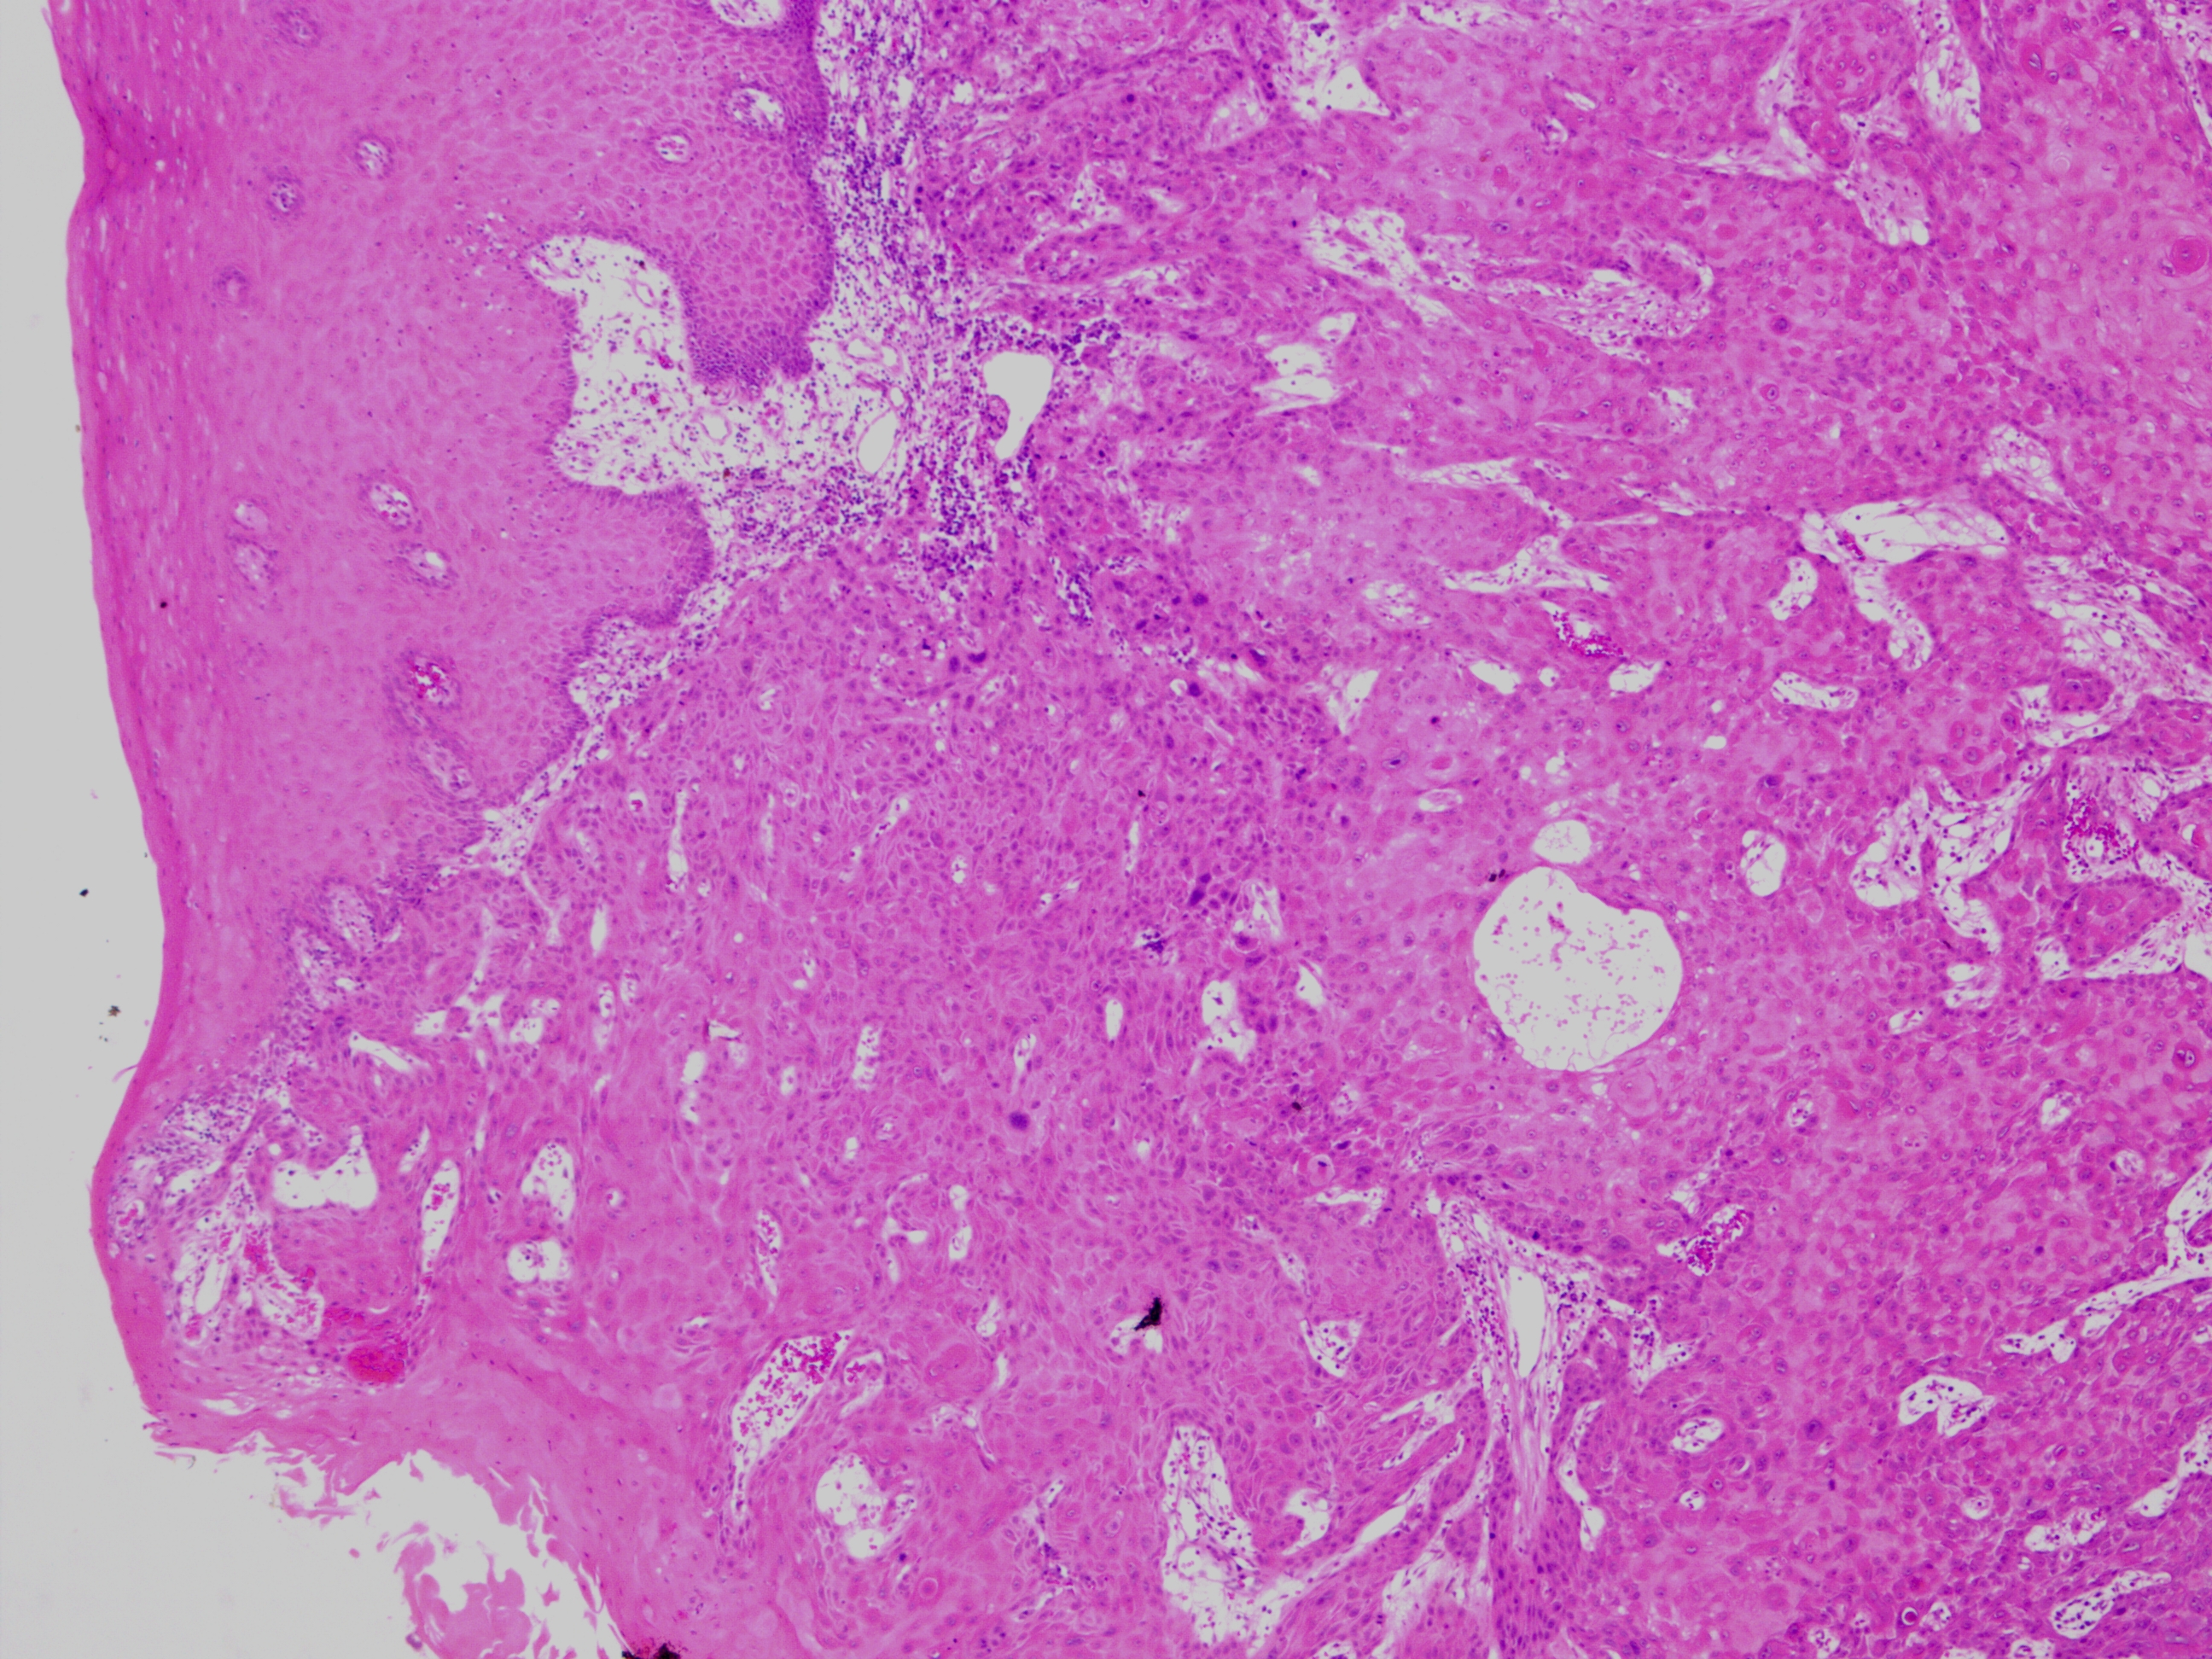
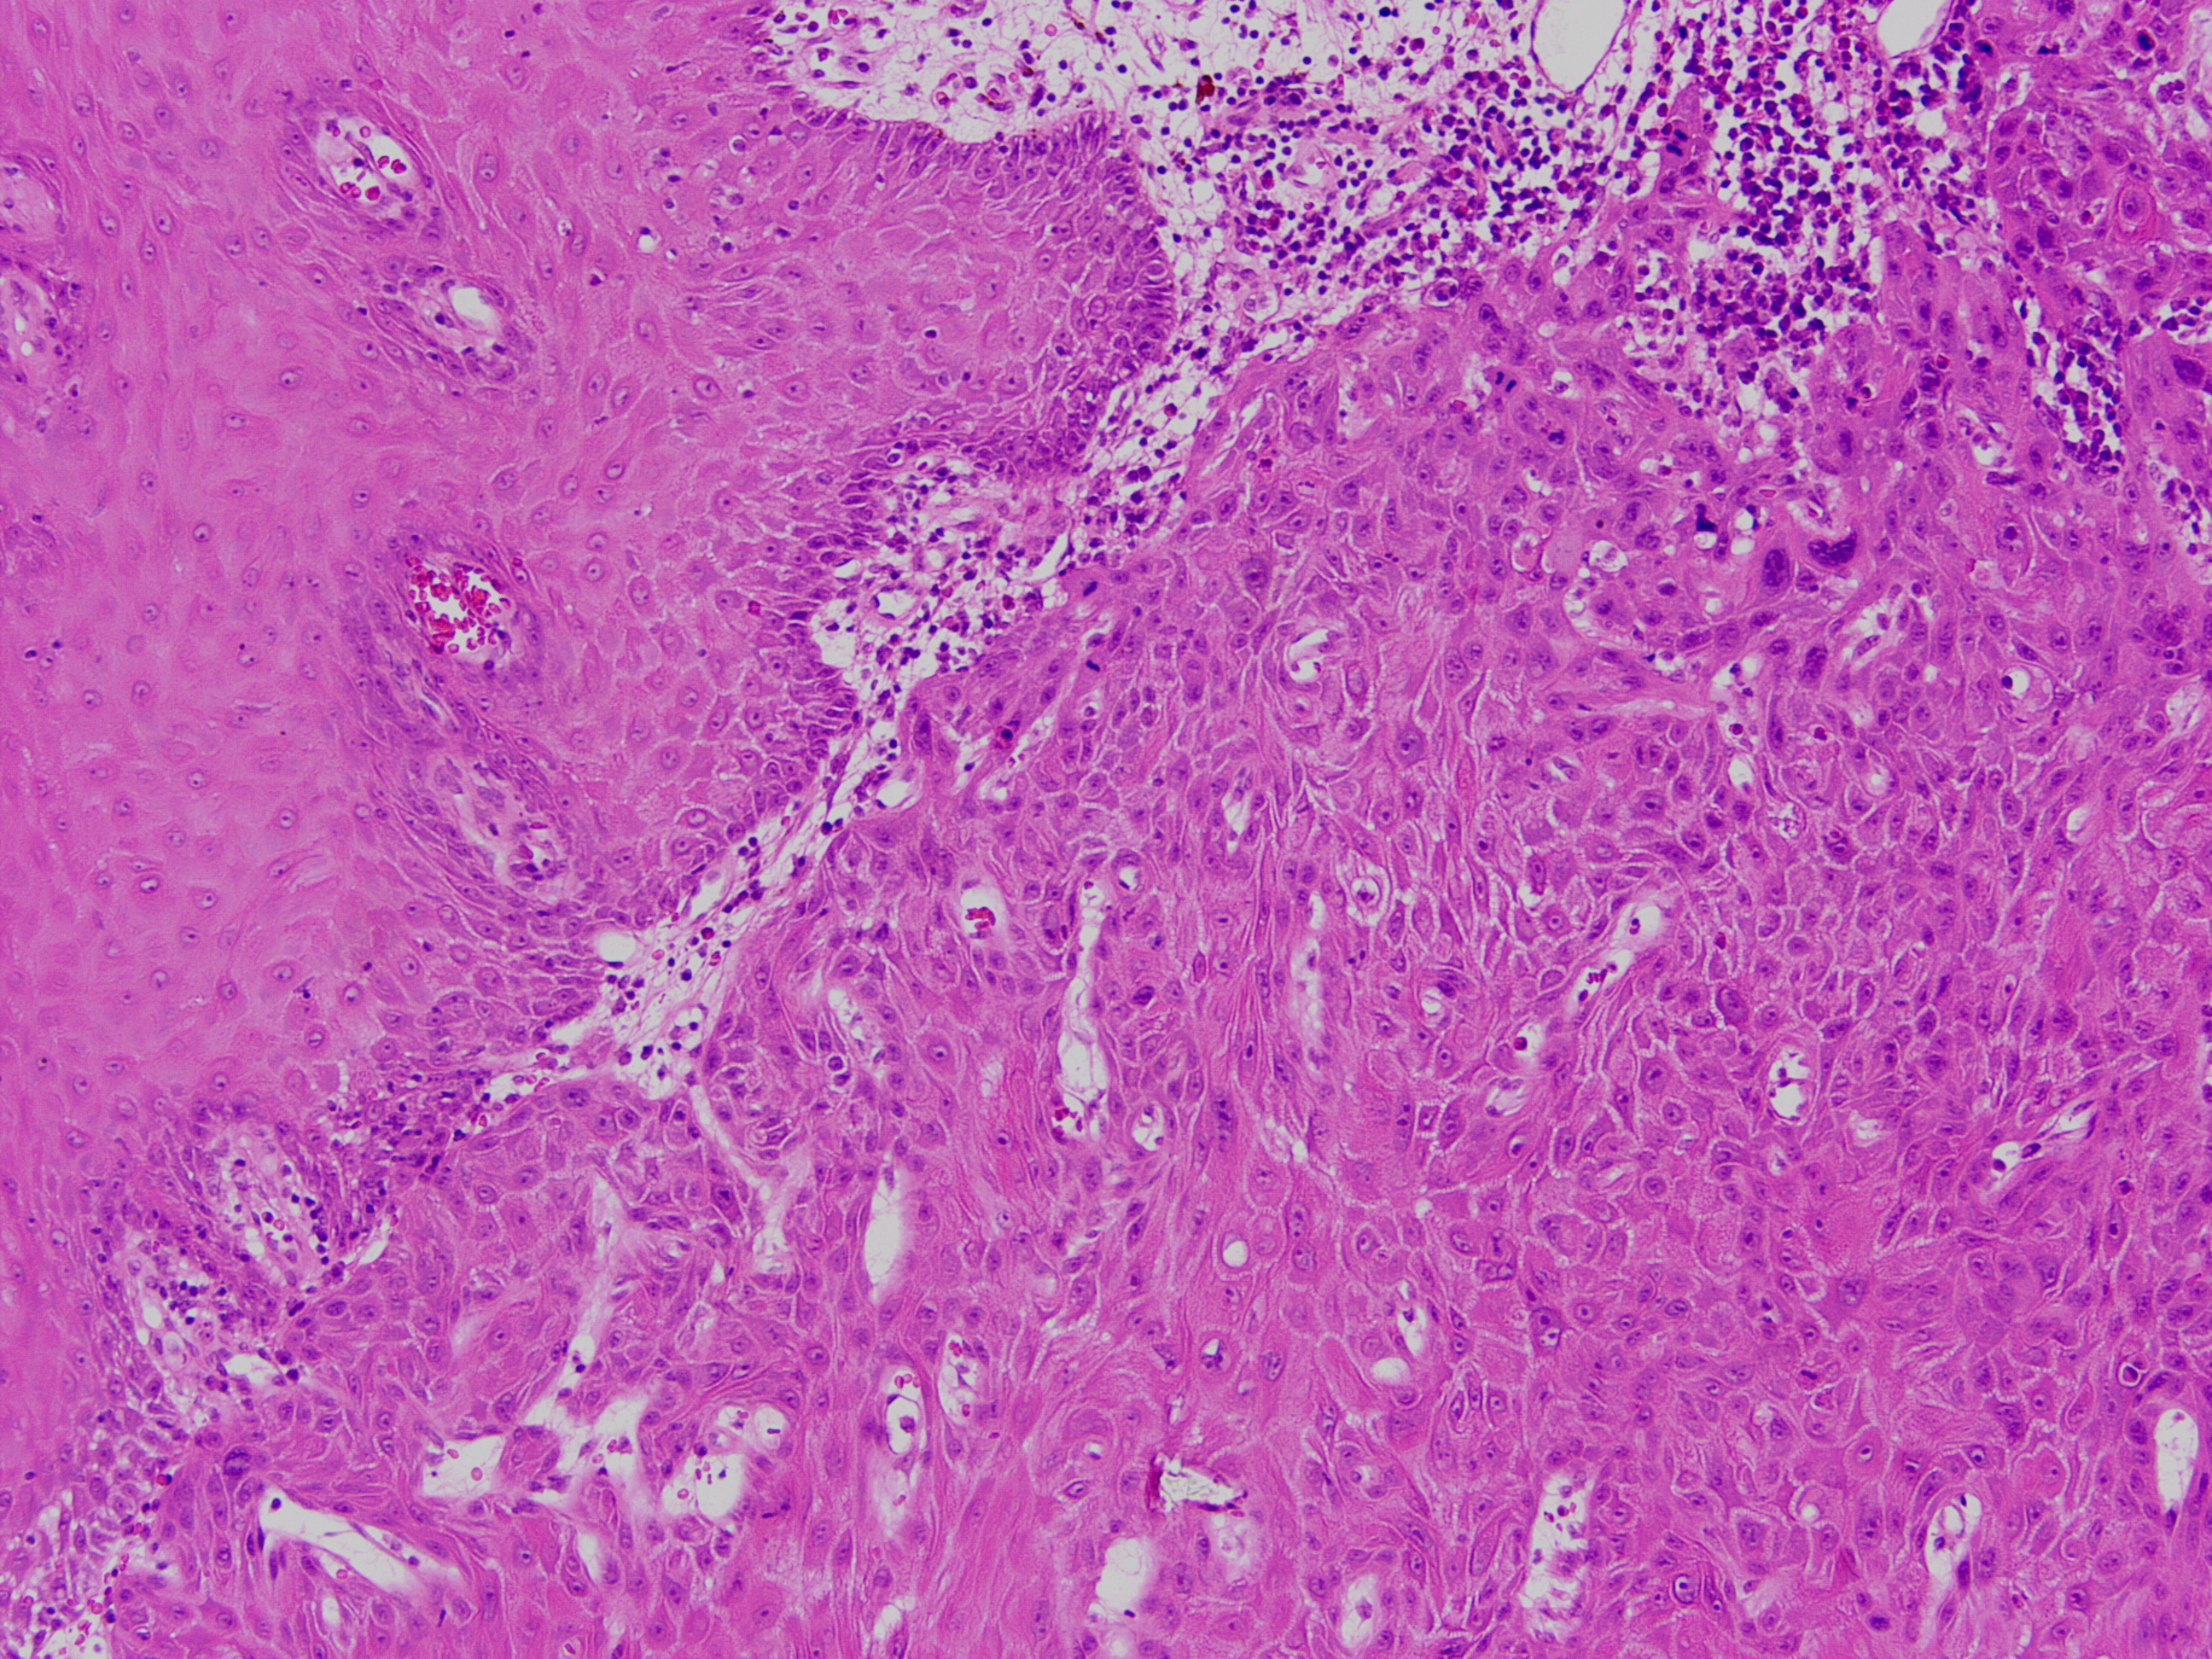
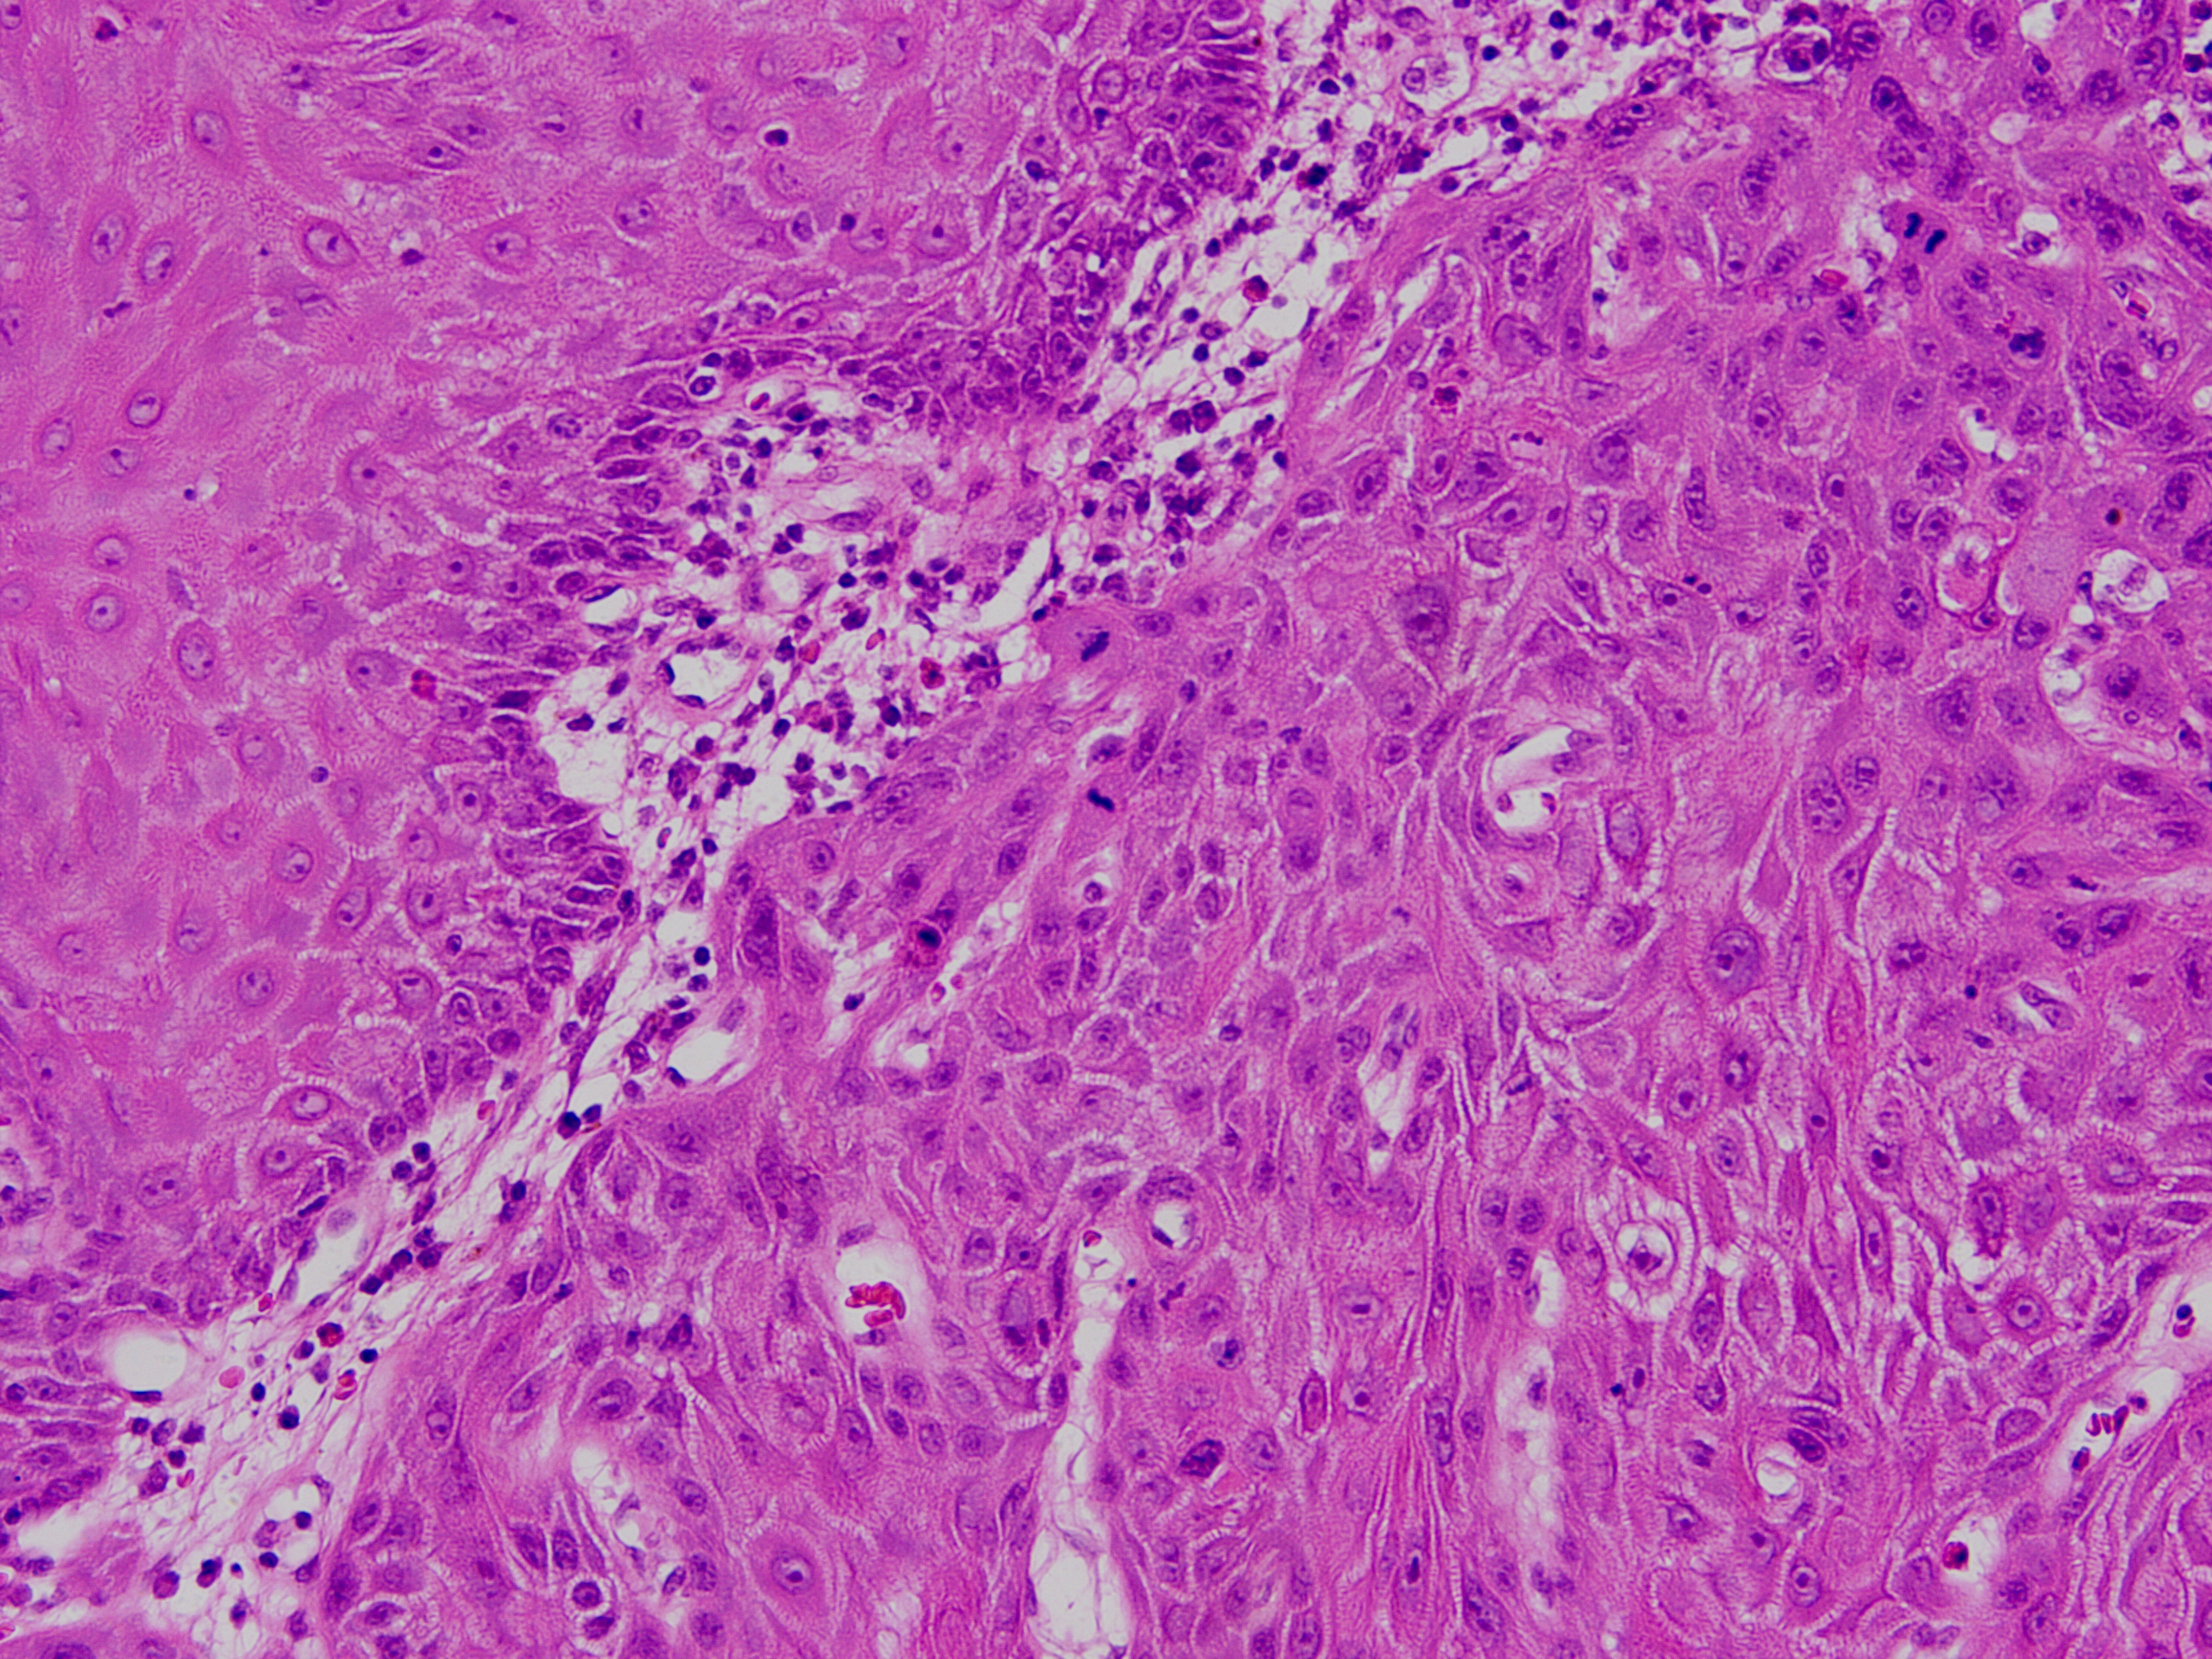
H&E-stained tissue from a patient who had surgery for a lesion of the tongue. The photos show the lesion at total magnifications of 40×, 100× and 200×, in that order.
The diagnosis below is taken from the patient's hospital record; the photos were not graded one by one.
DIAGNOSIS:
Moderately differentiated squamous cell carcinoma of the tongue.